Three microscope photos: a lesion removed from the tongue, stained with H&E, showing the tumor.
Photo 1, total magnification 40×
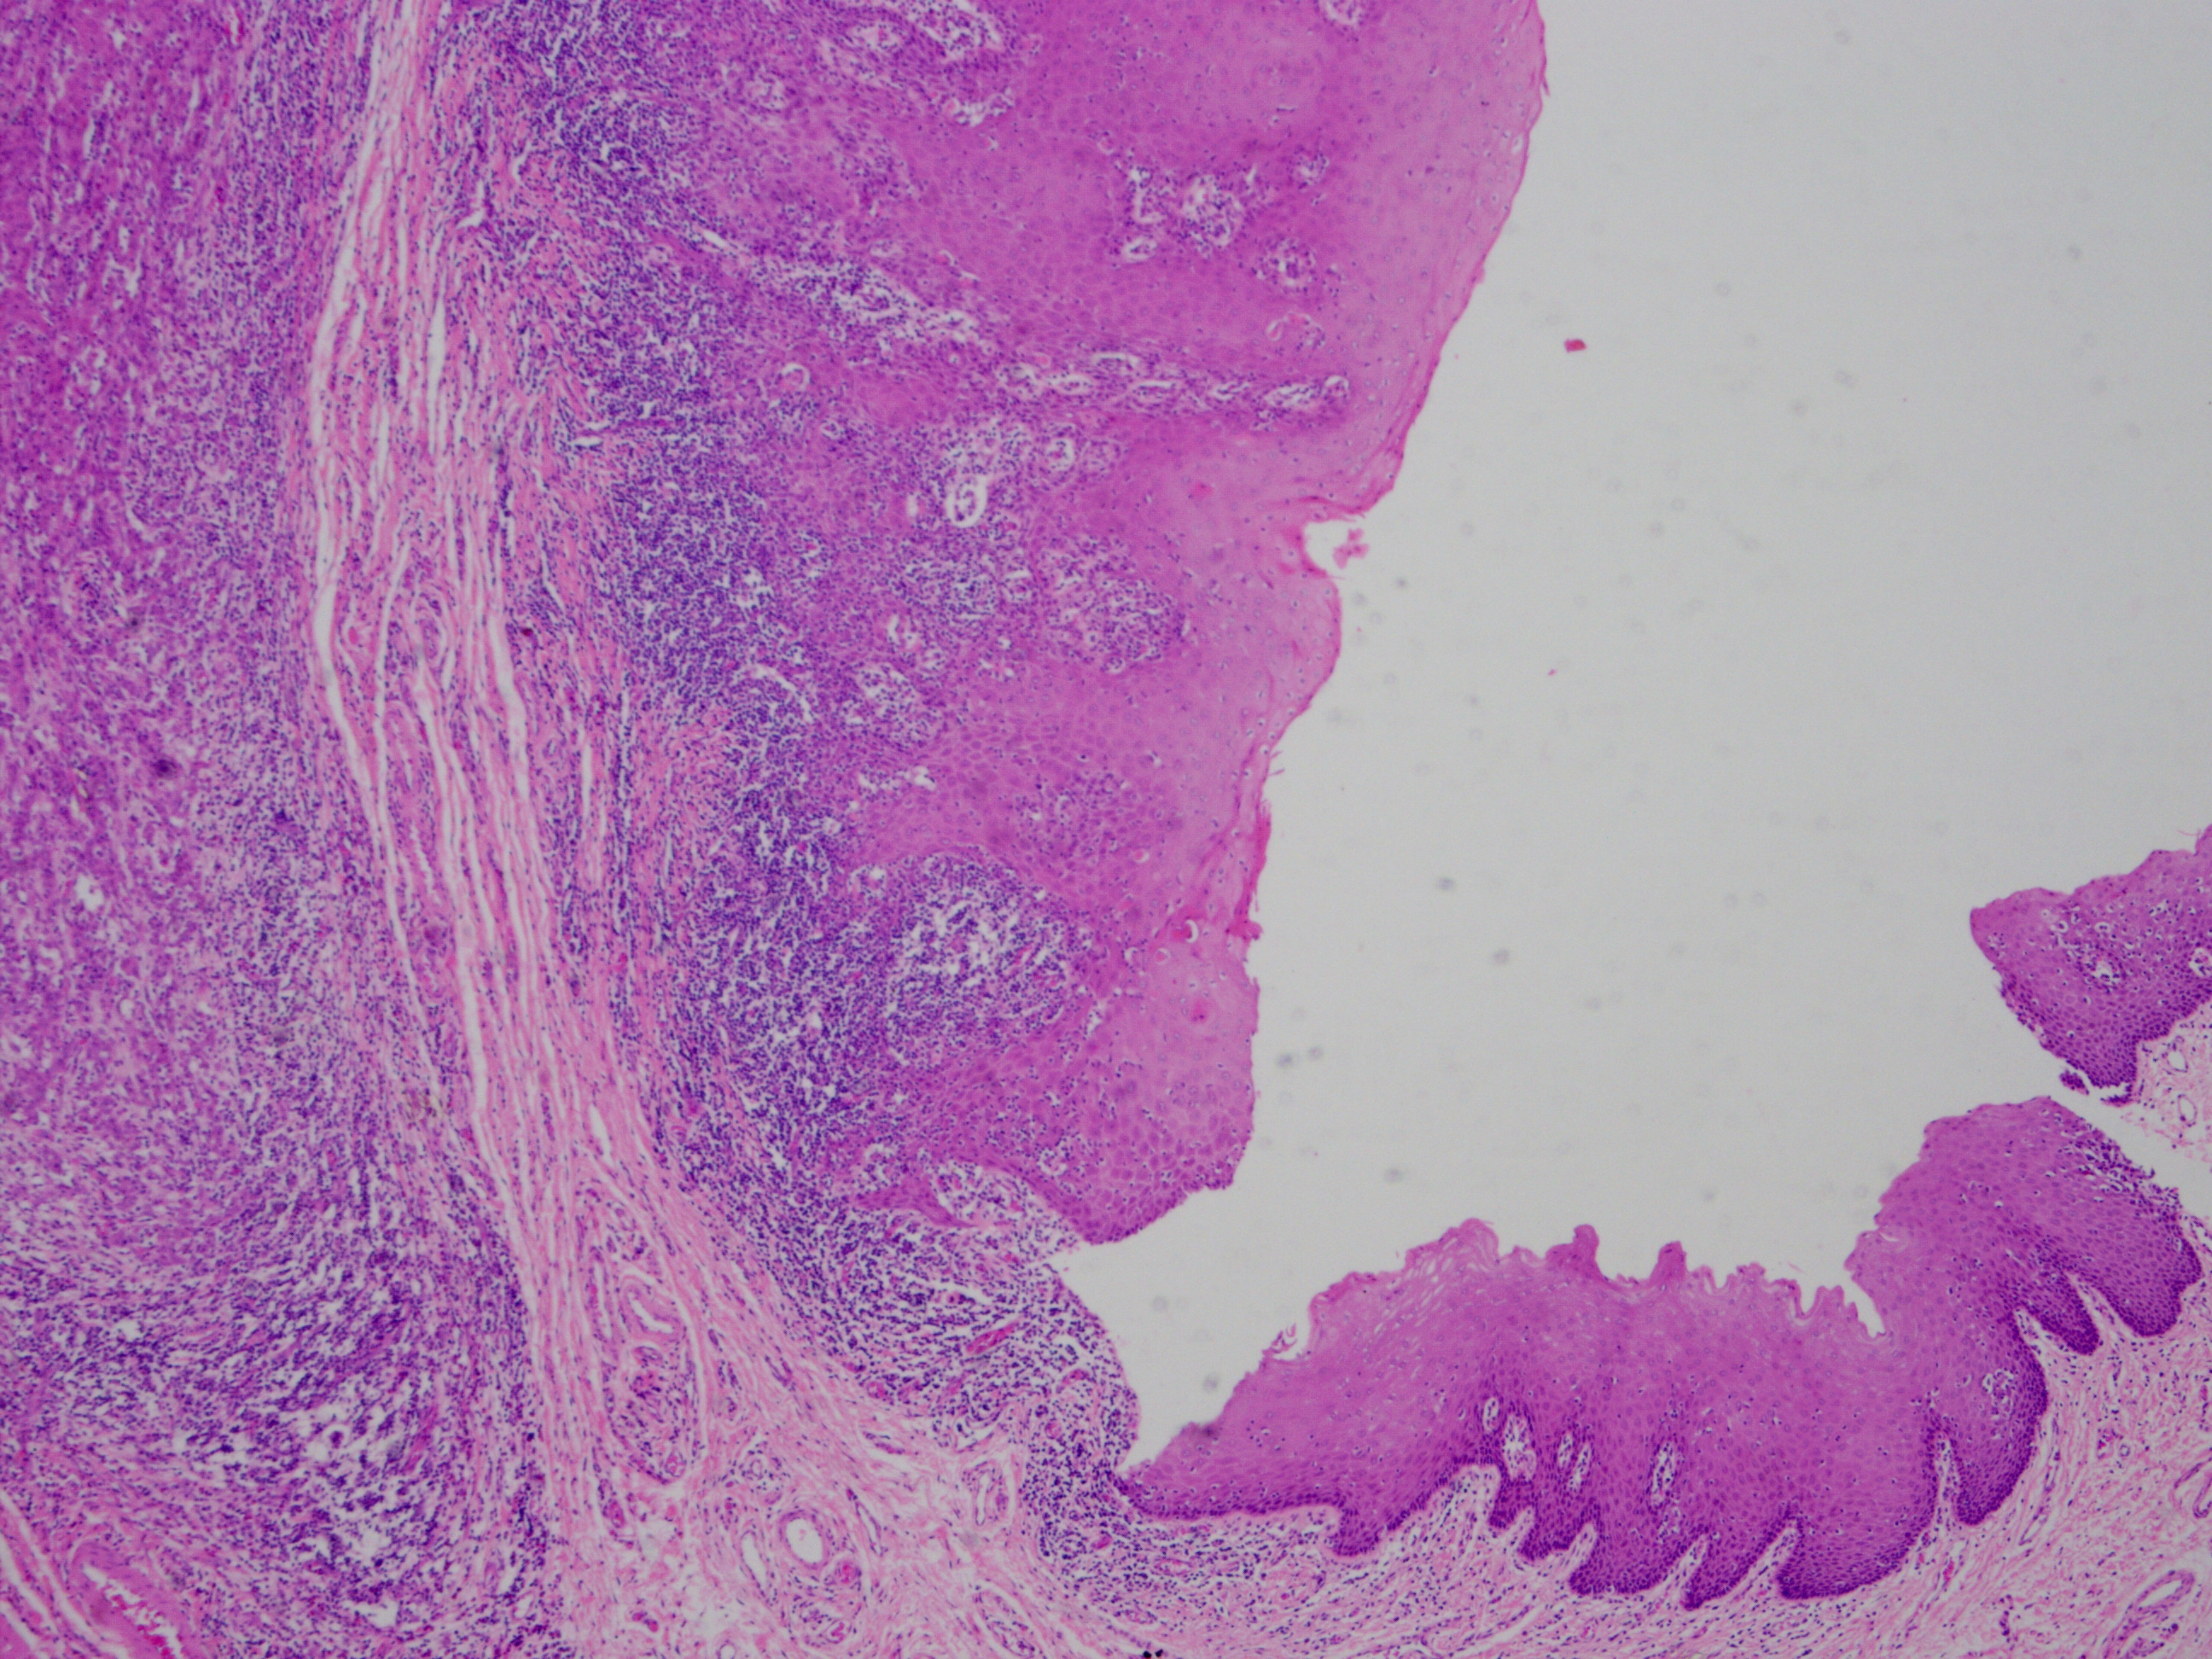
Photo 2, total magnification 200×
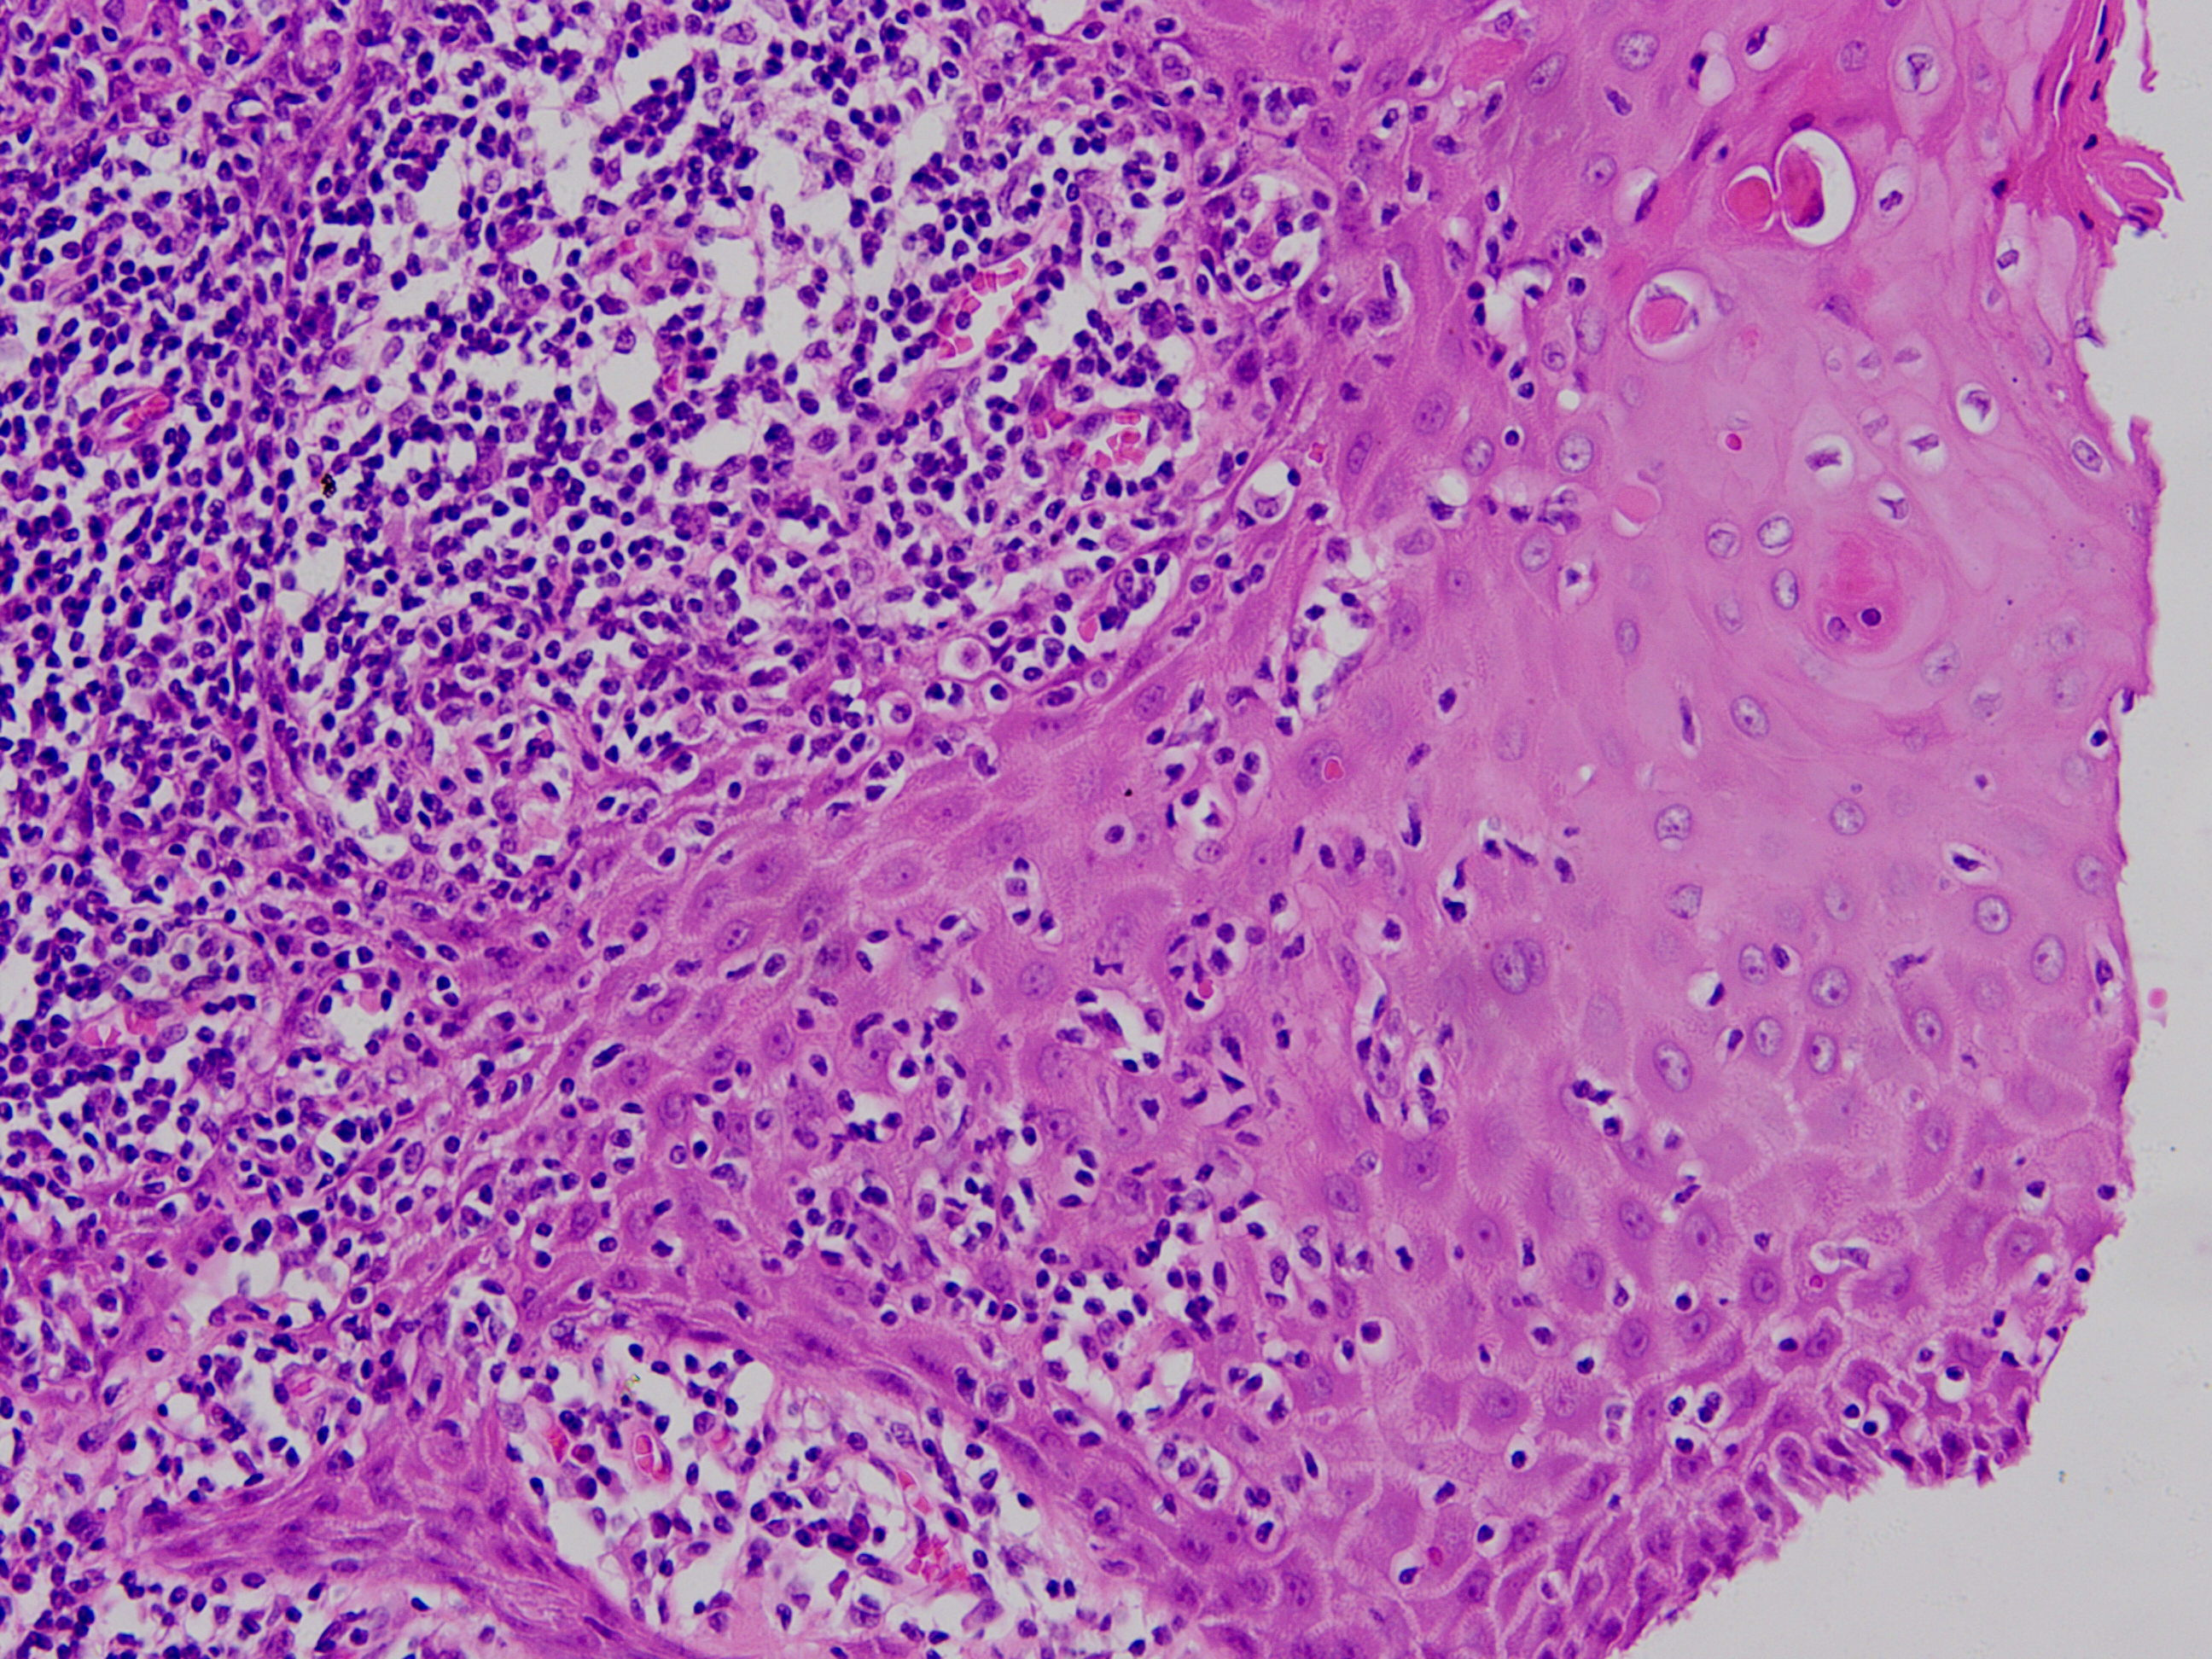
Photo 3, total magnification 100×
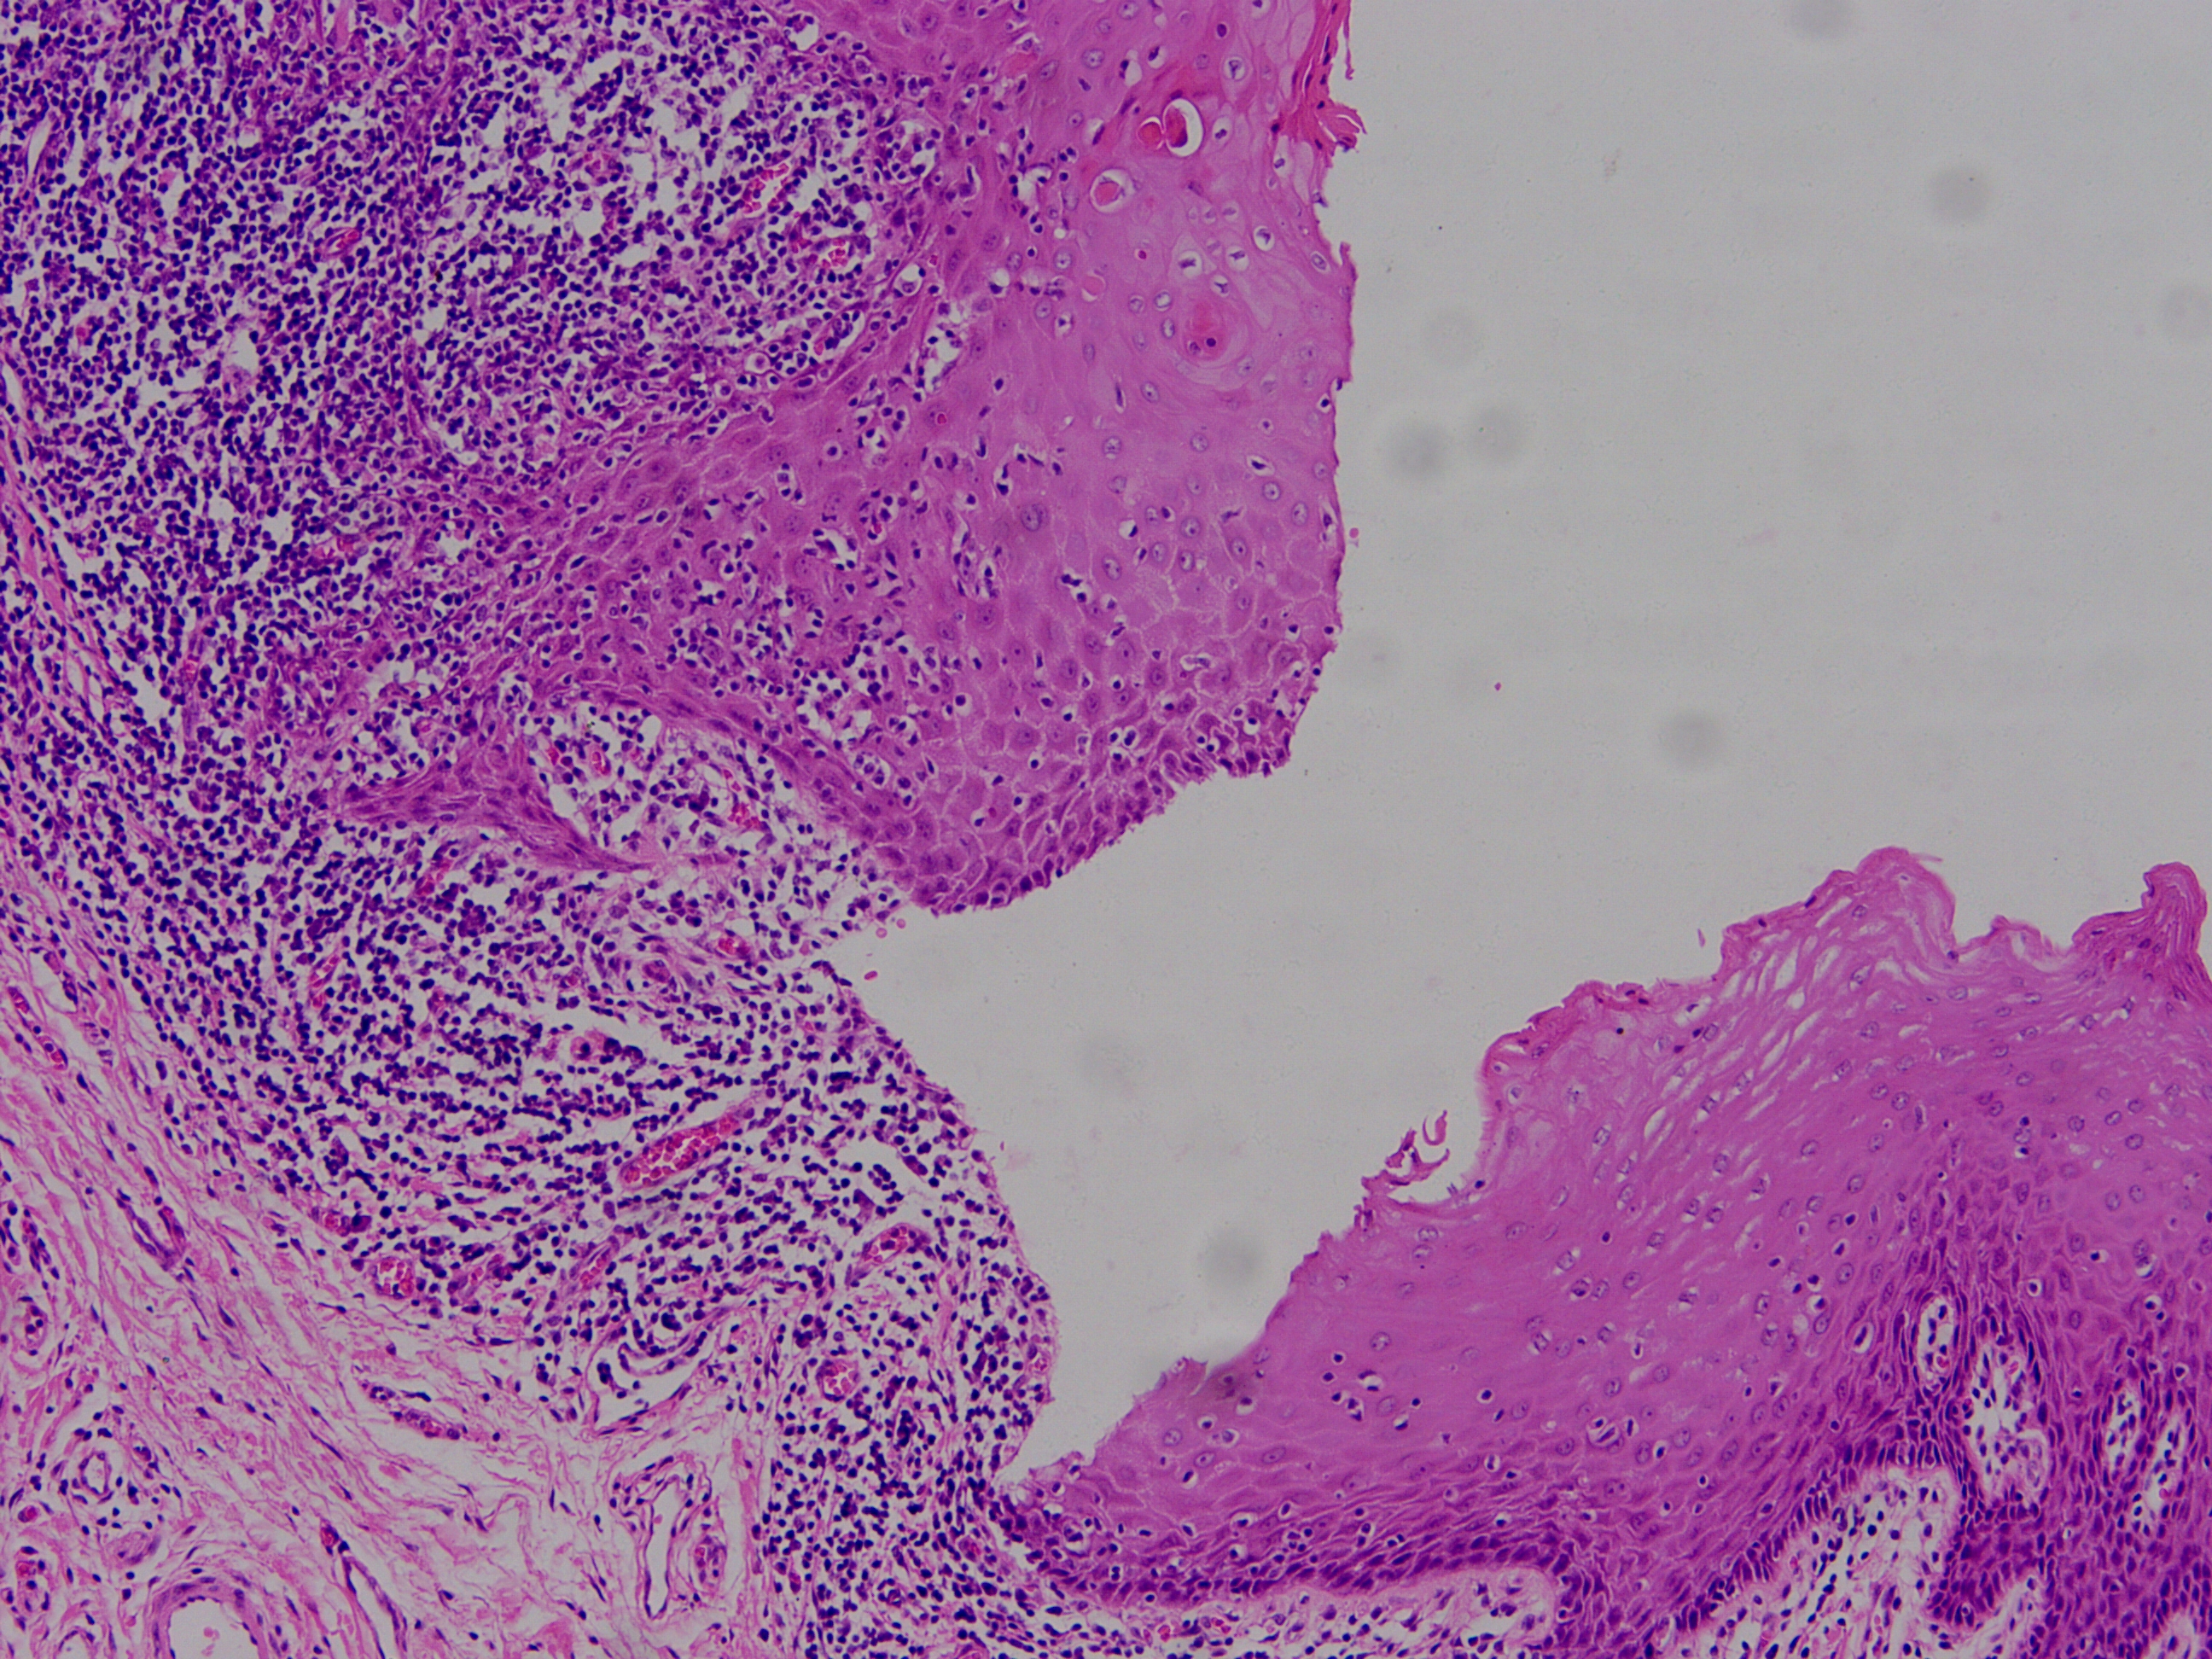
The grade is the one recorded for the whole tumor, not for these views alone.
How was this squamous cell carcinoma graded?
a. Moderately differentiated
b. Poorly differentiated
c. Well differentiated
Answer: a. Moderately differentiated.